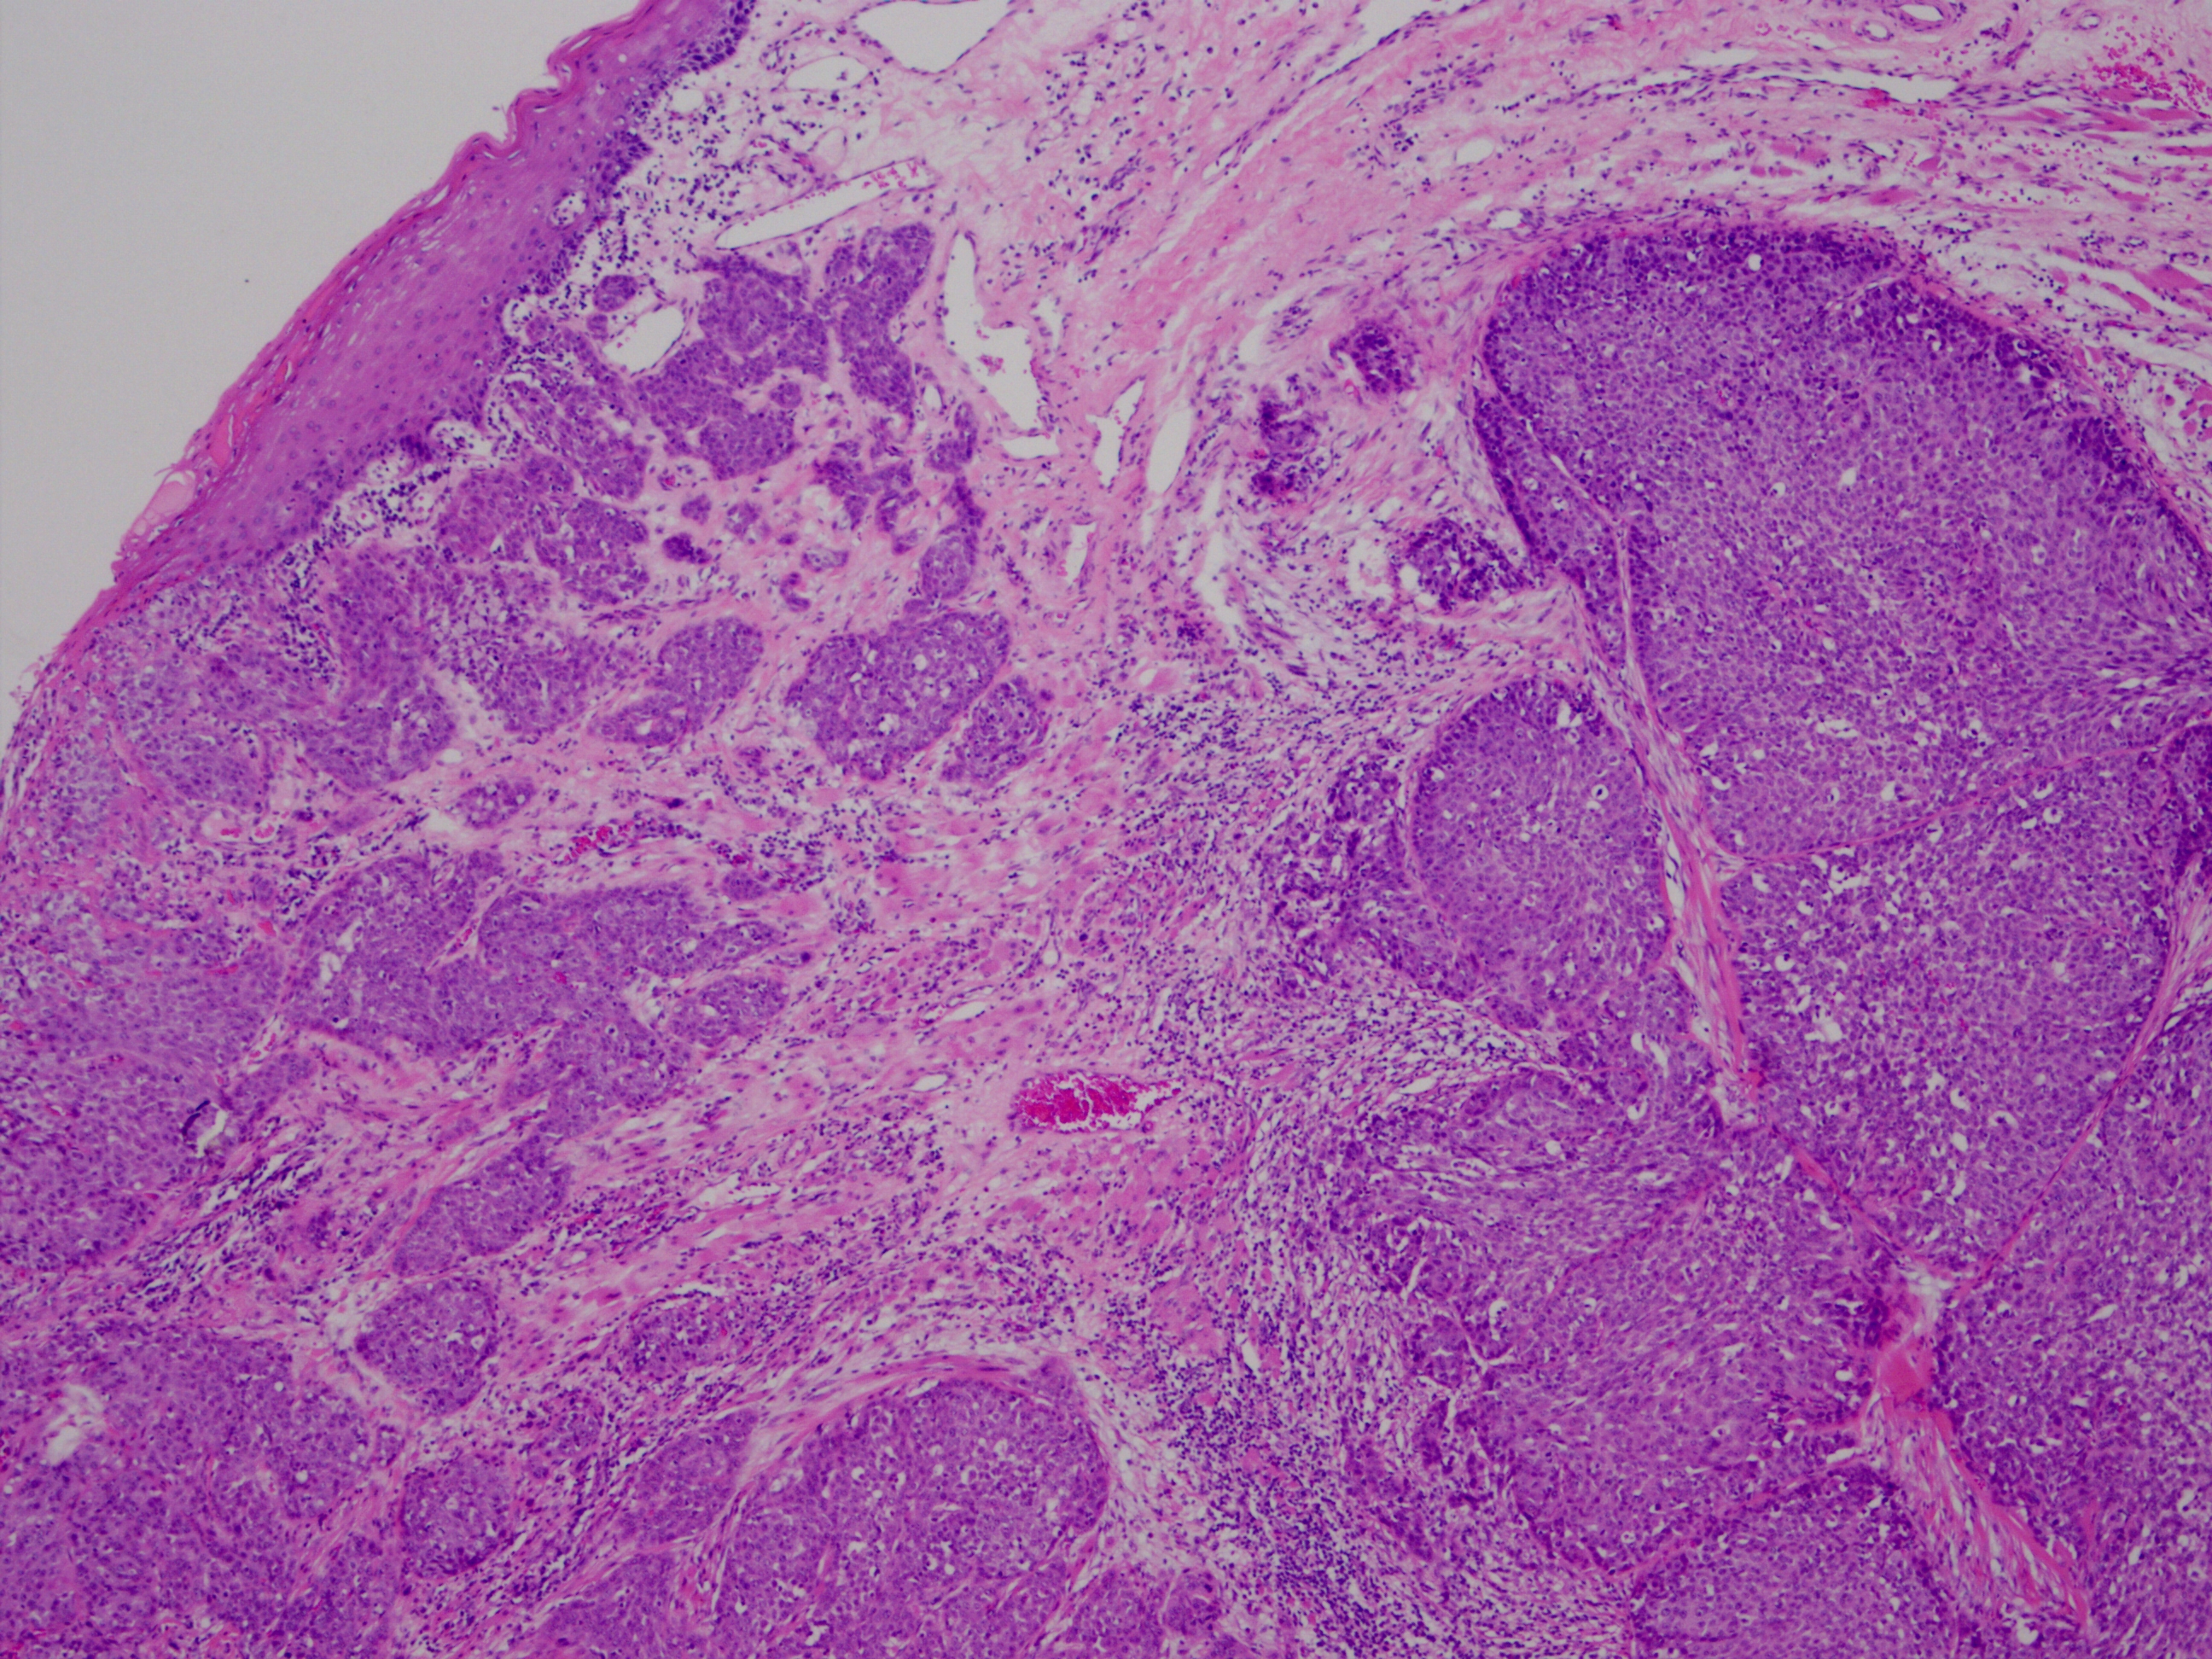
Image 1: H&E stain, ×40.
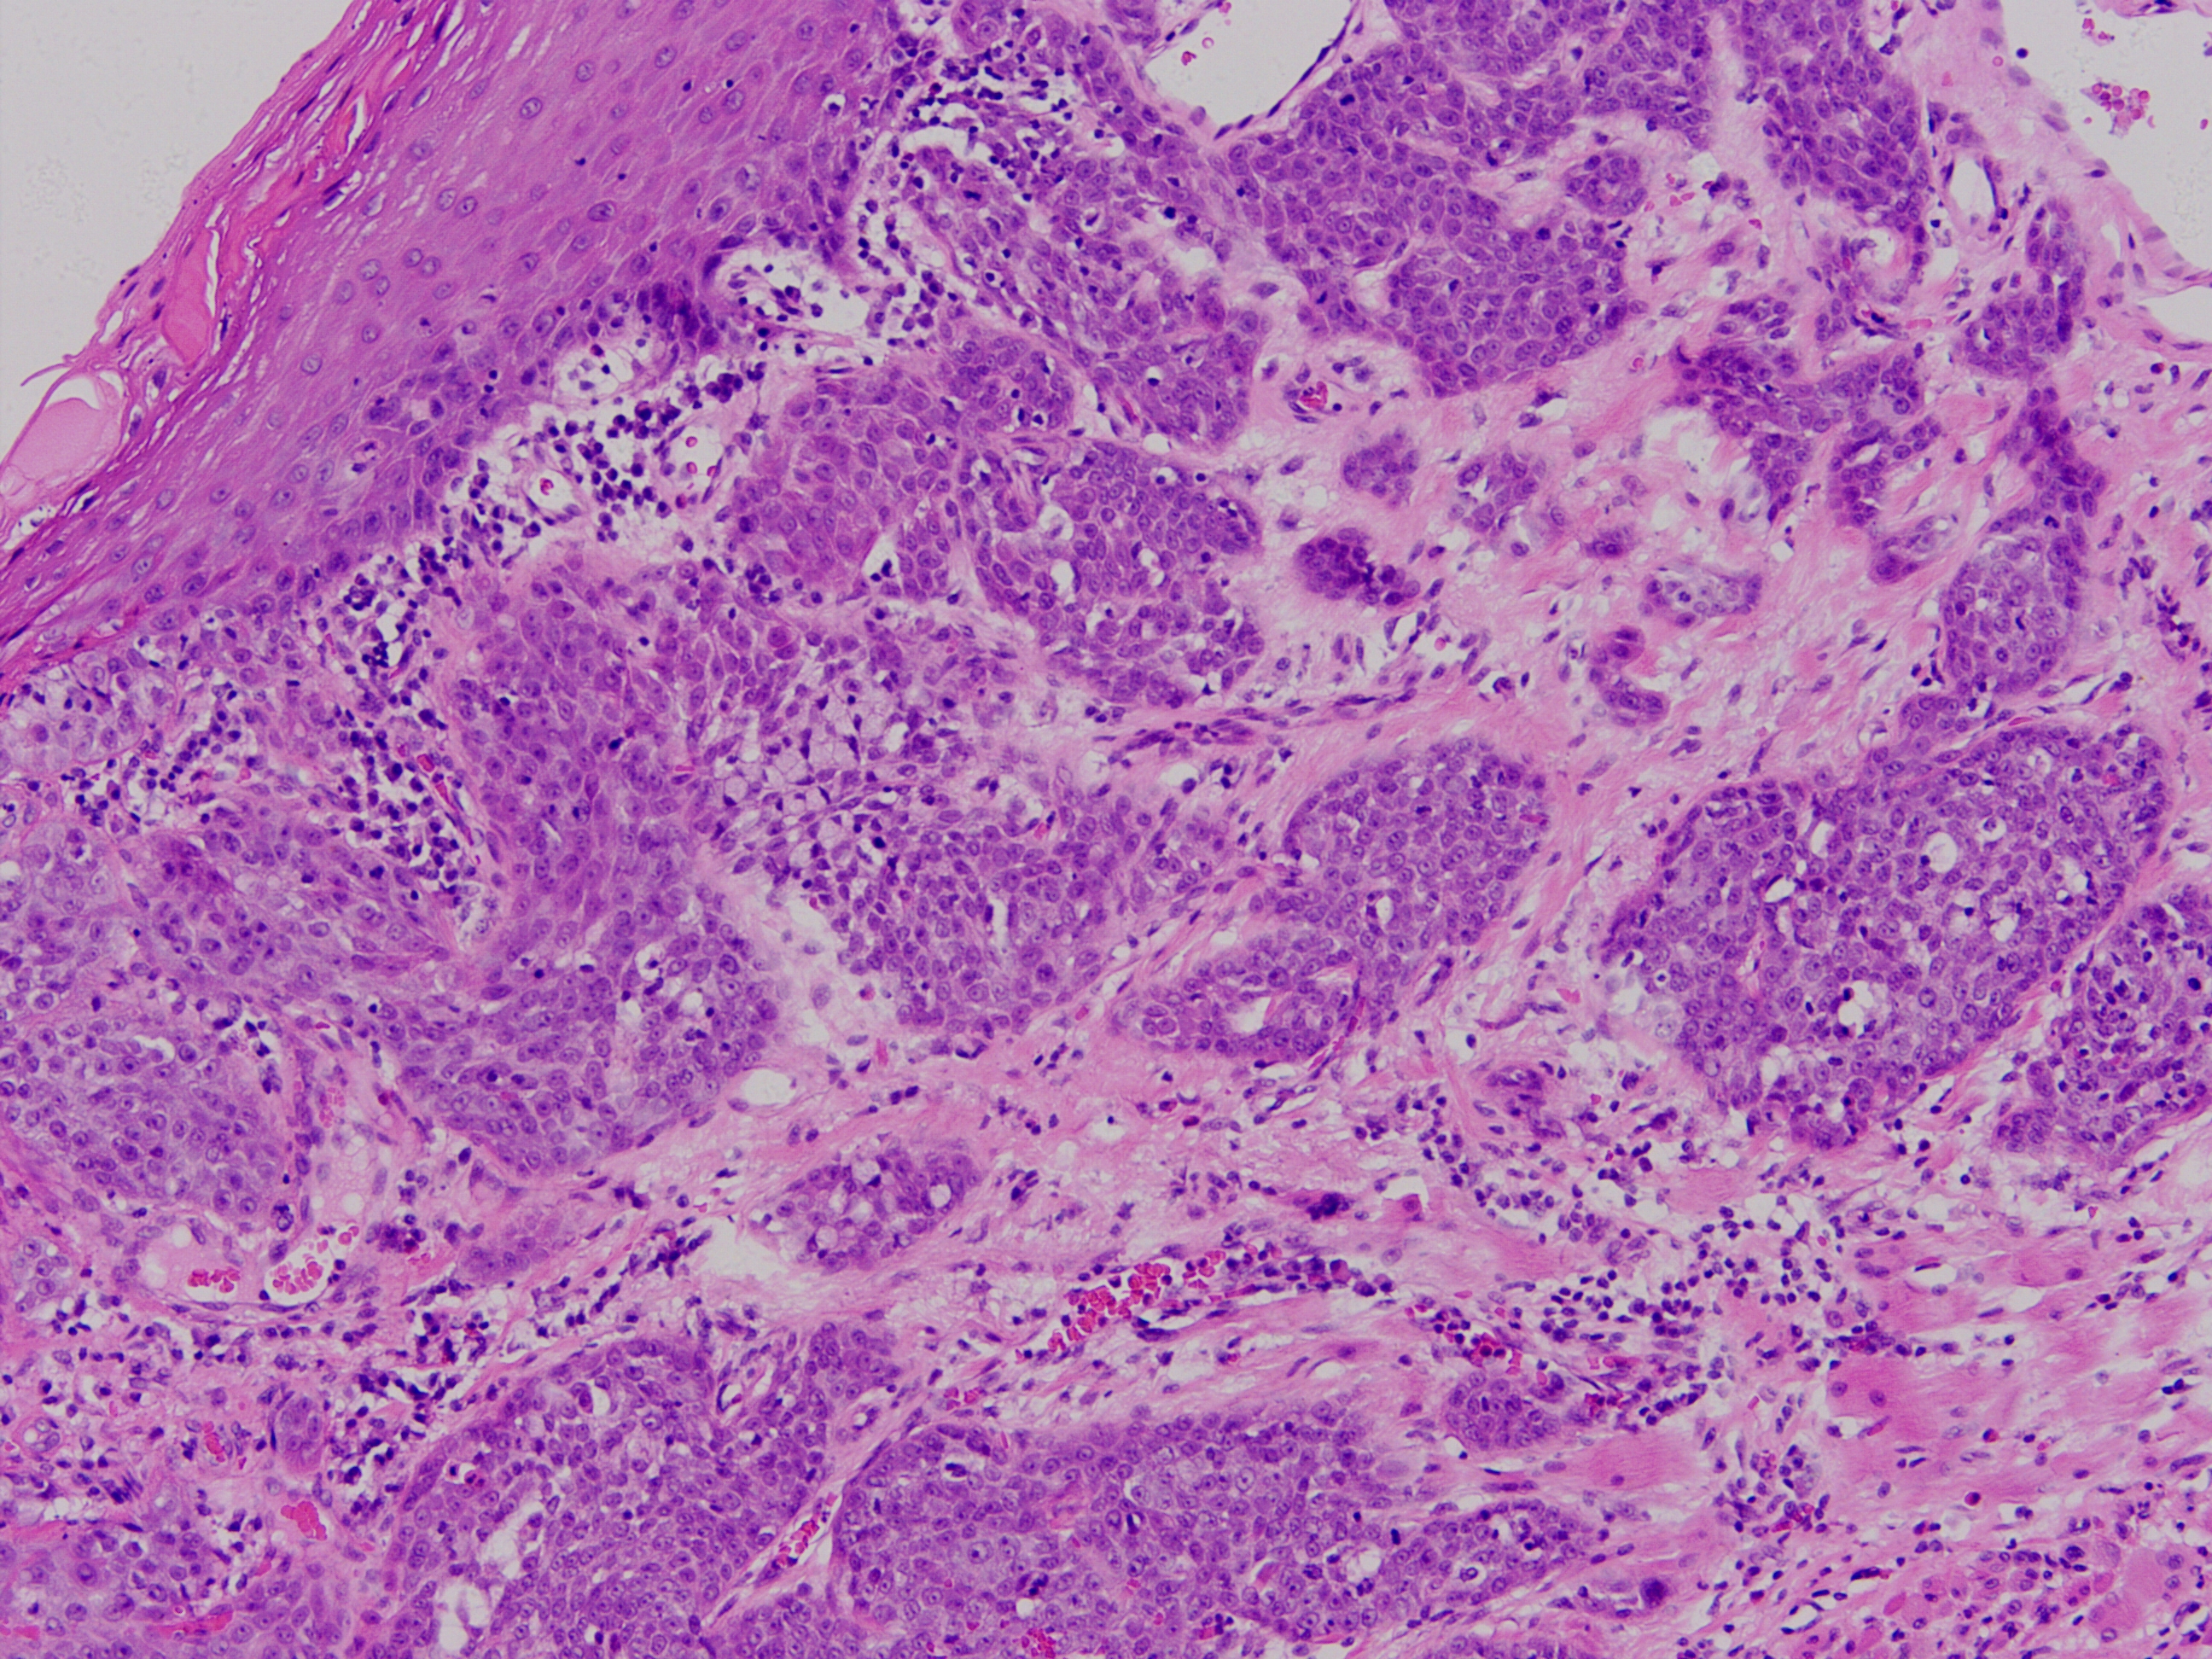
Image 2: H&E stain, ×100.
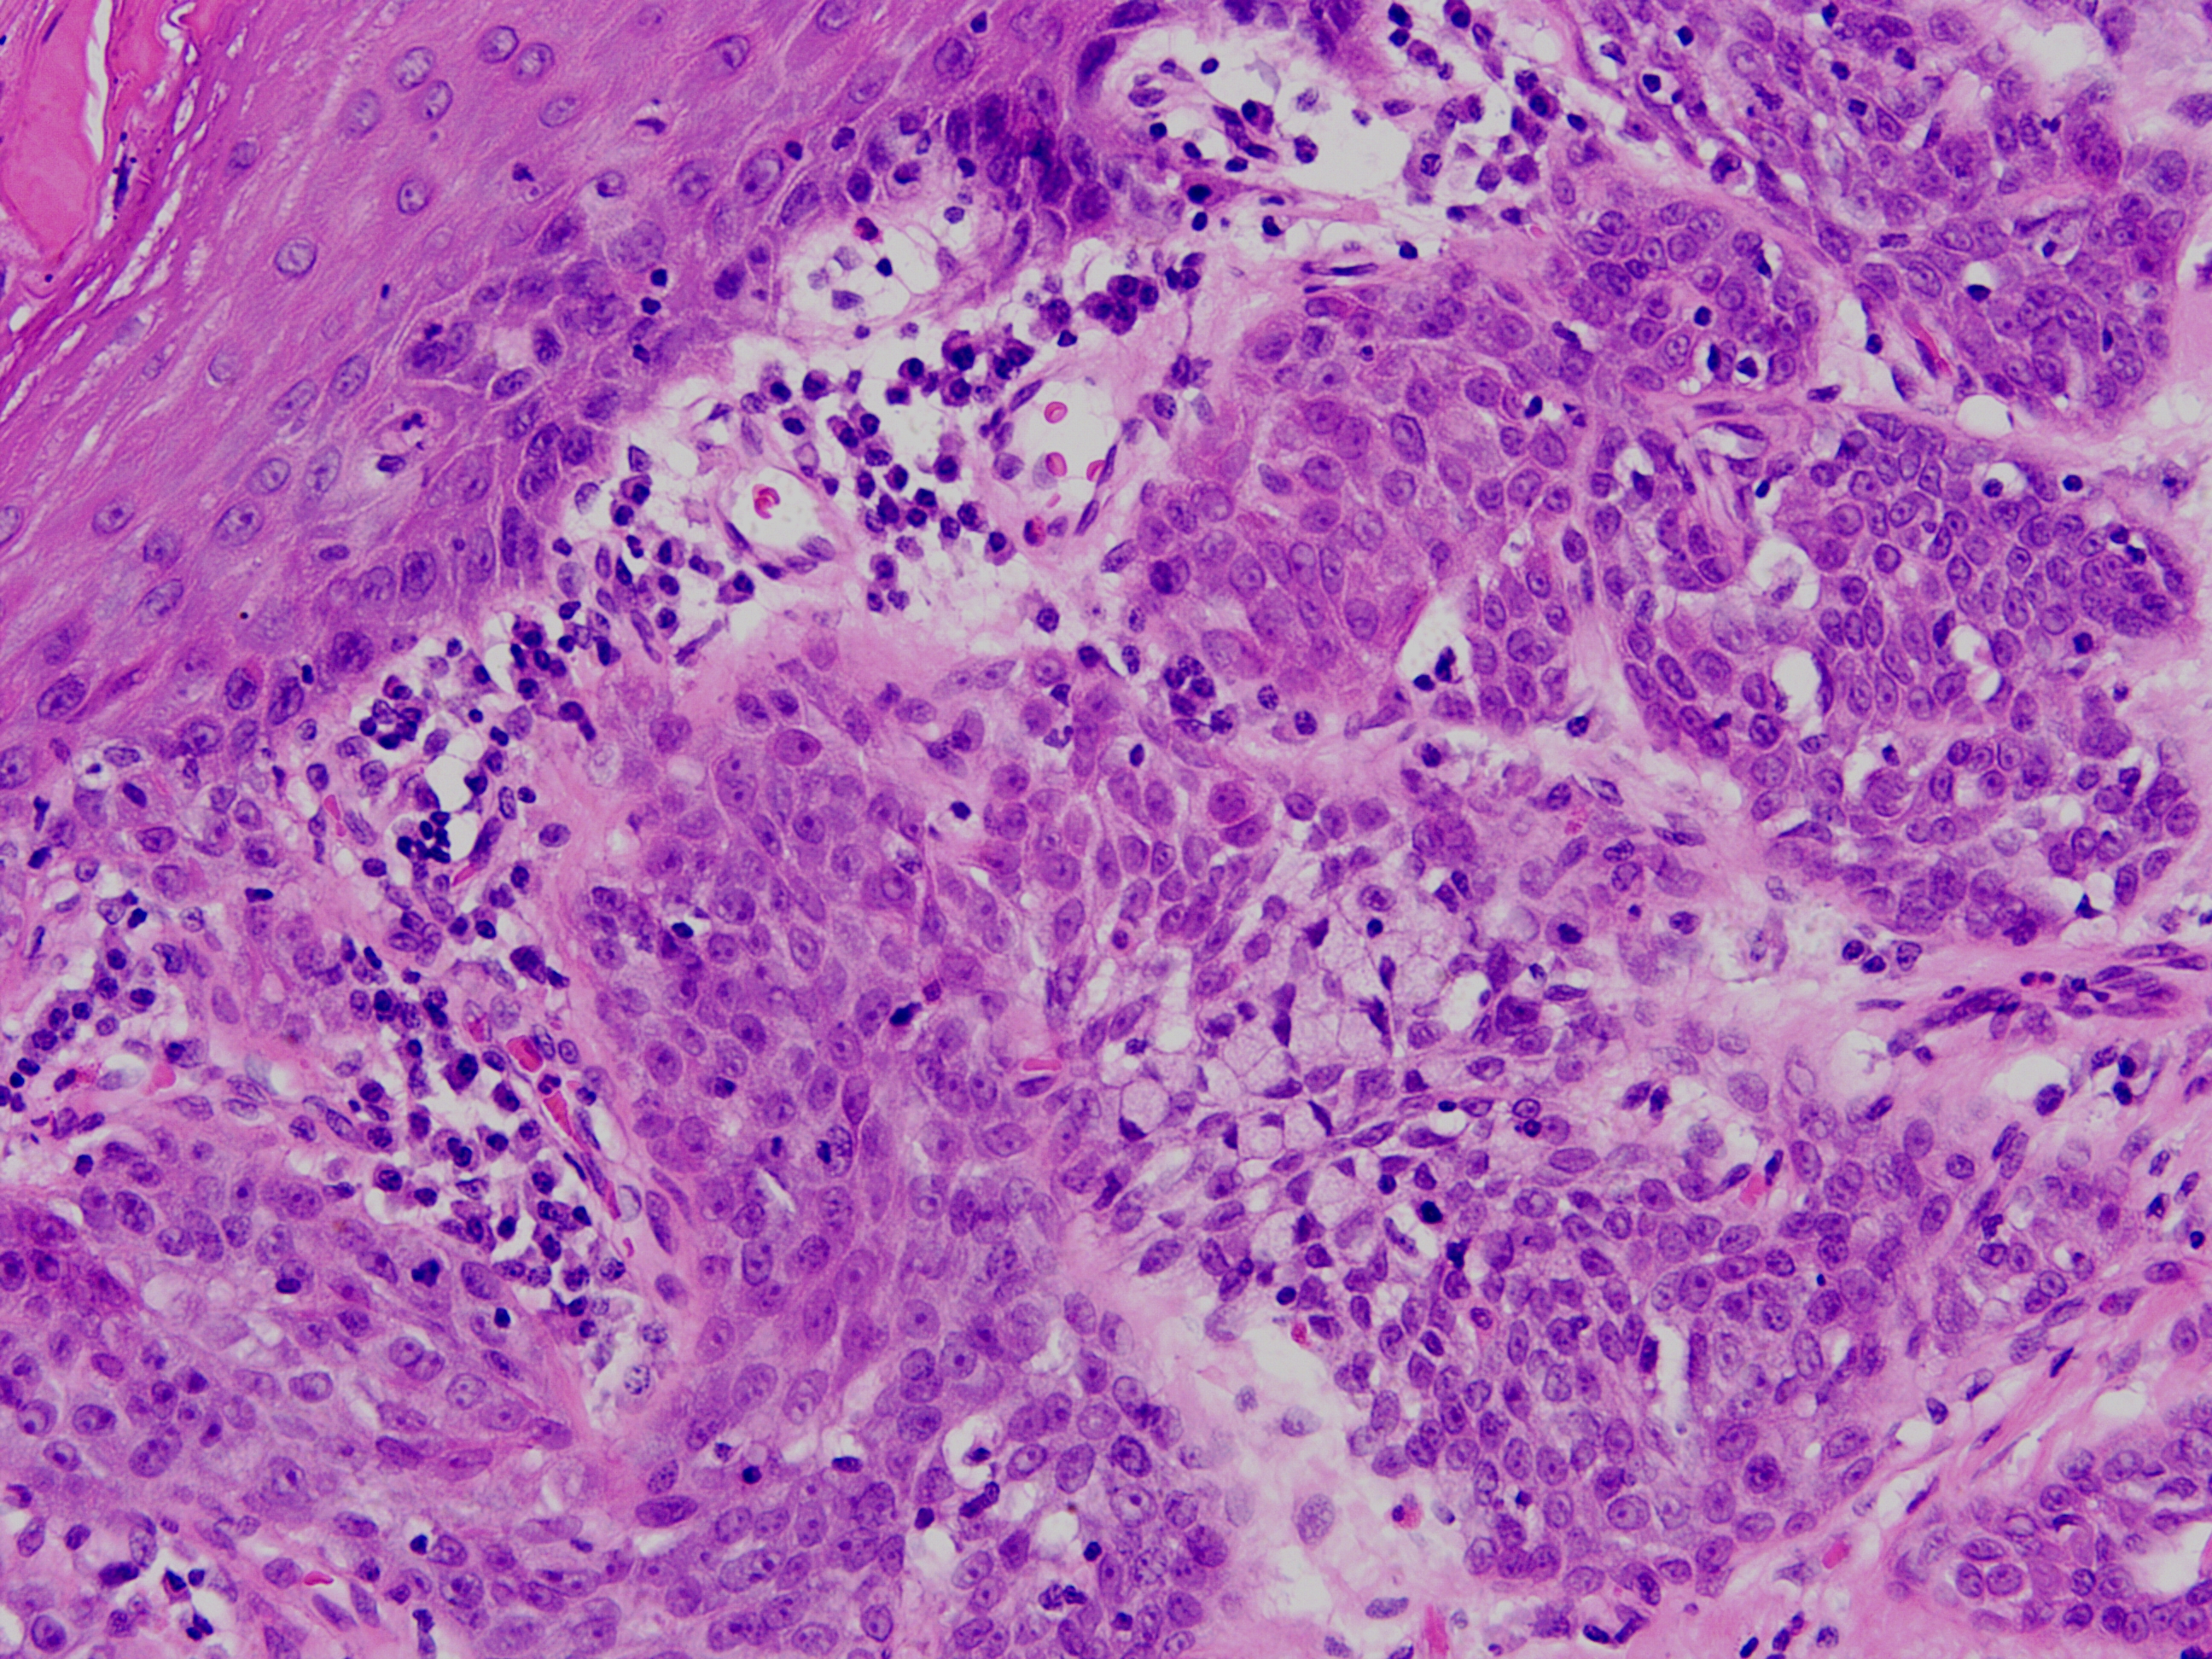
Image 3: H&E stain, ×200.
Histology of a lesion of the tongue (H&E). The pathologist photographed the tumor.
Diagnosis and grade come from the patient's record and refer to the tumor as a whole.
Pathology gave a diagnosis of squamous cell carcinoma, moderately differentiated.